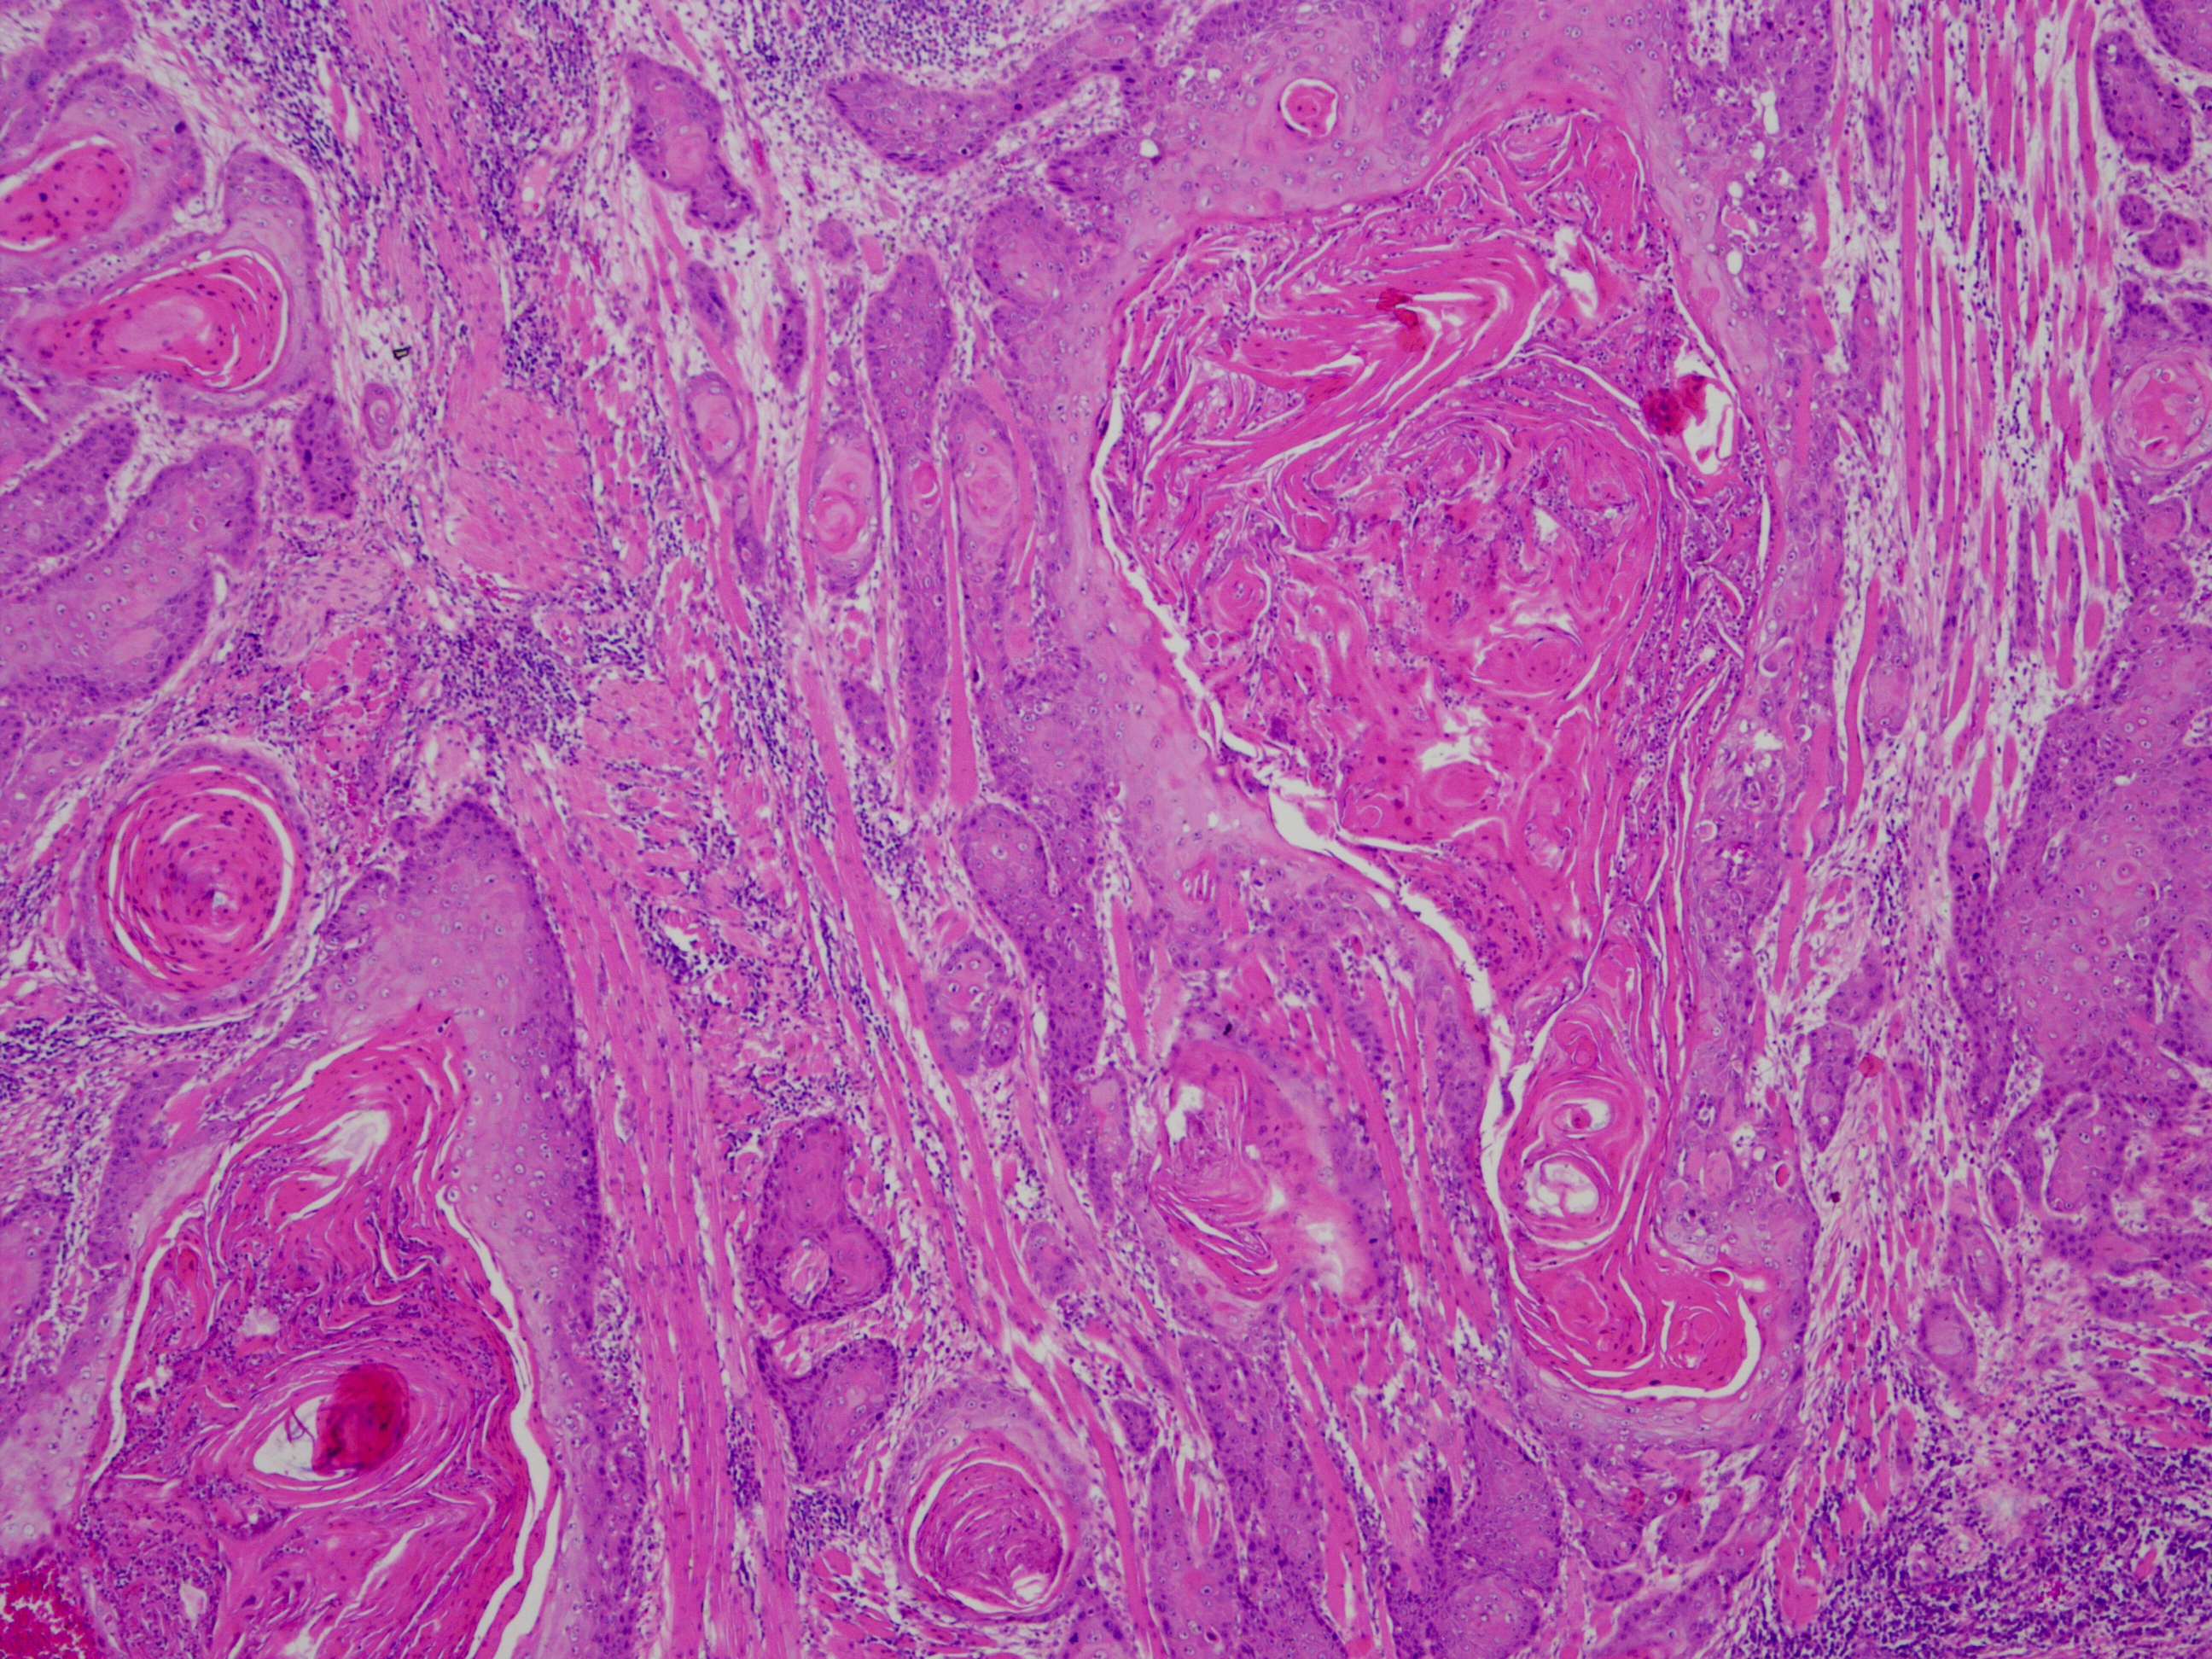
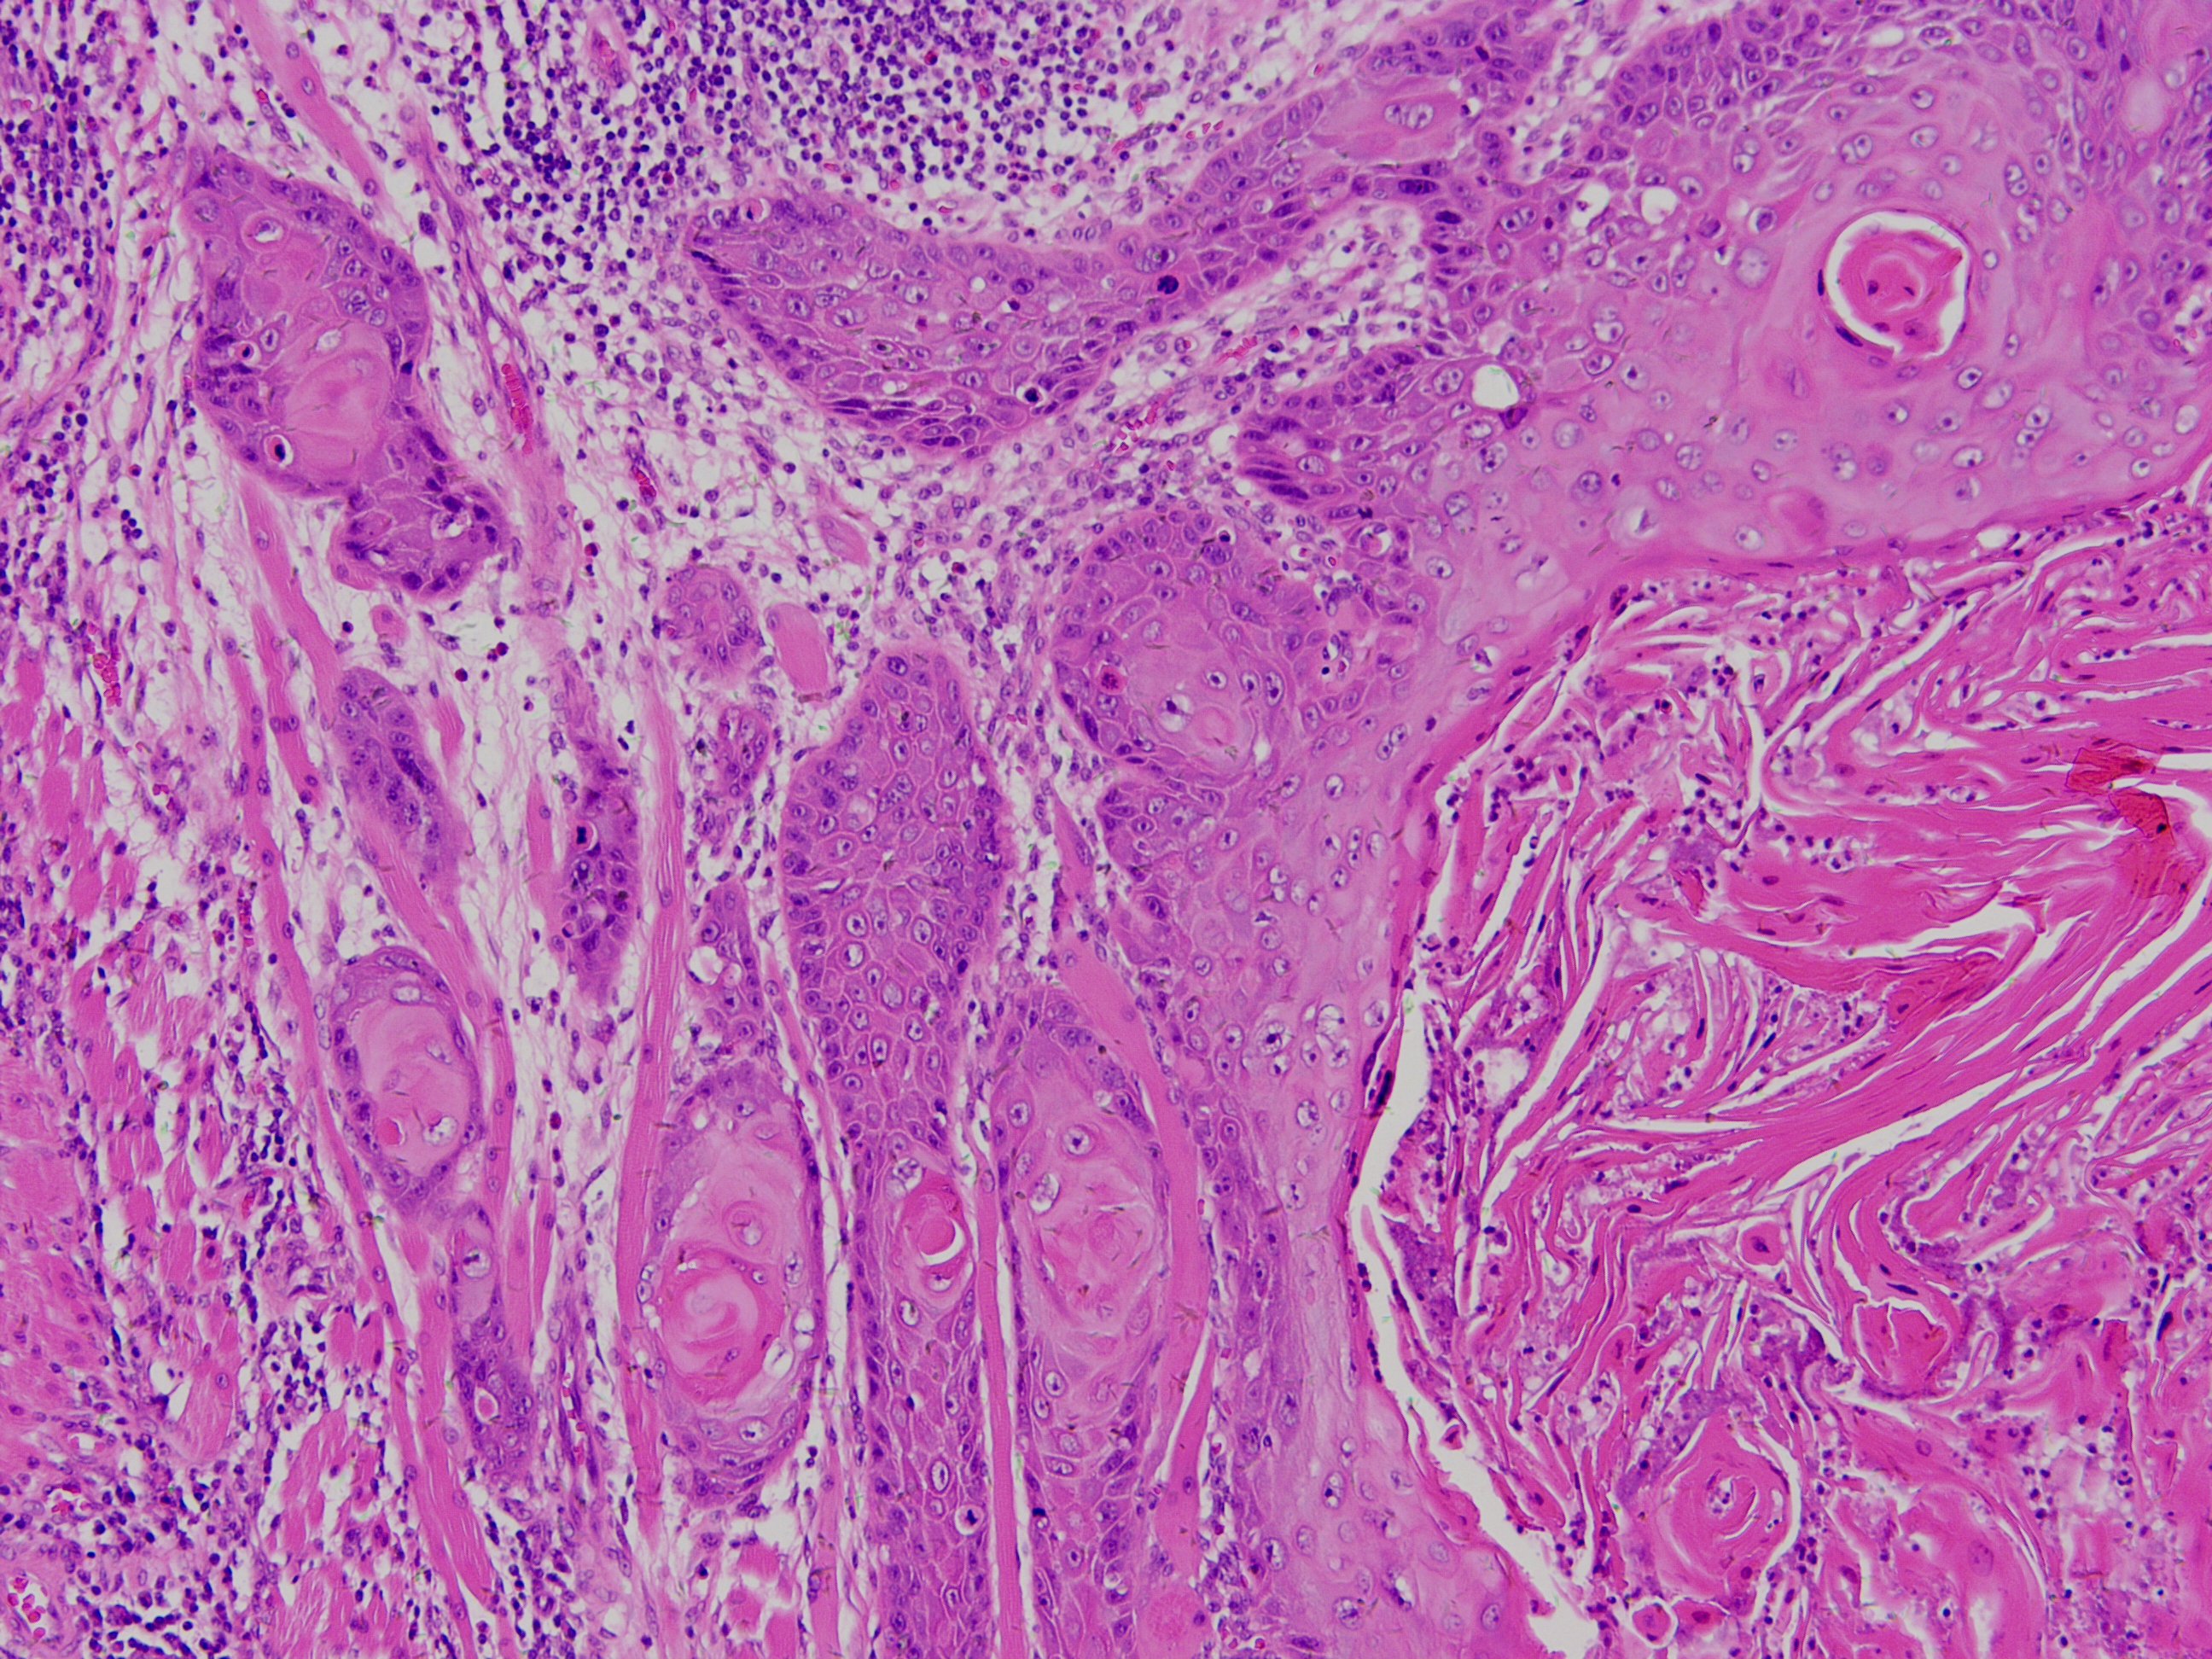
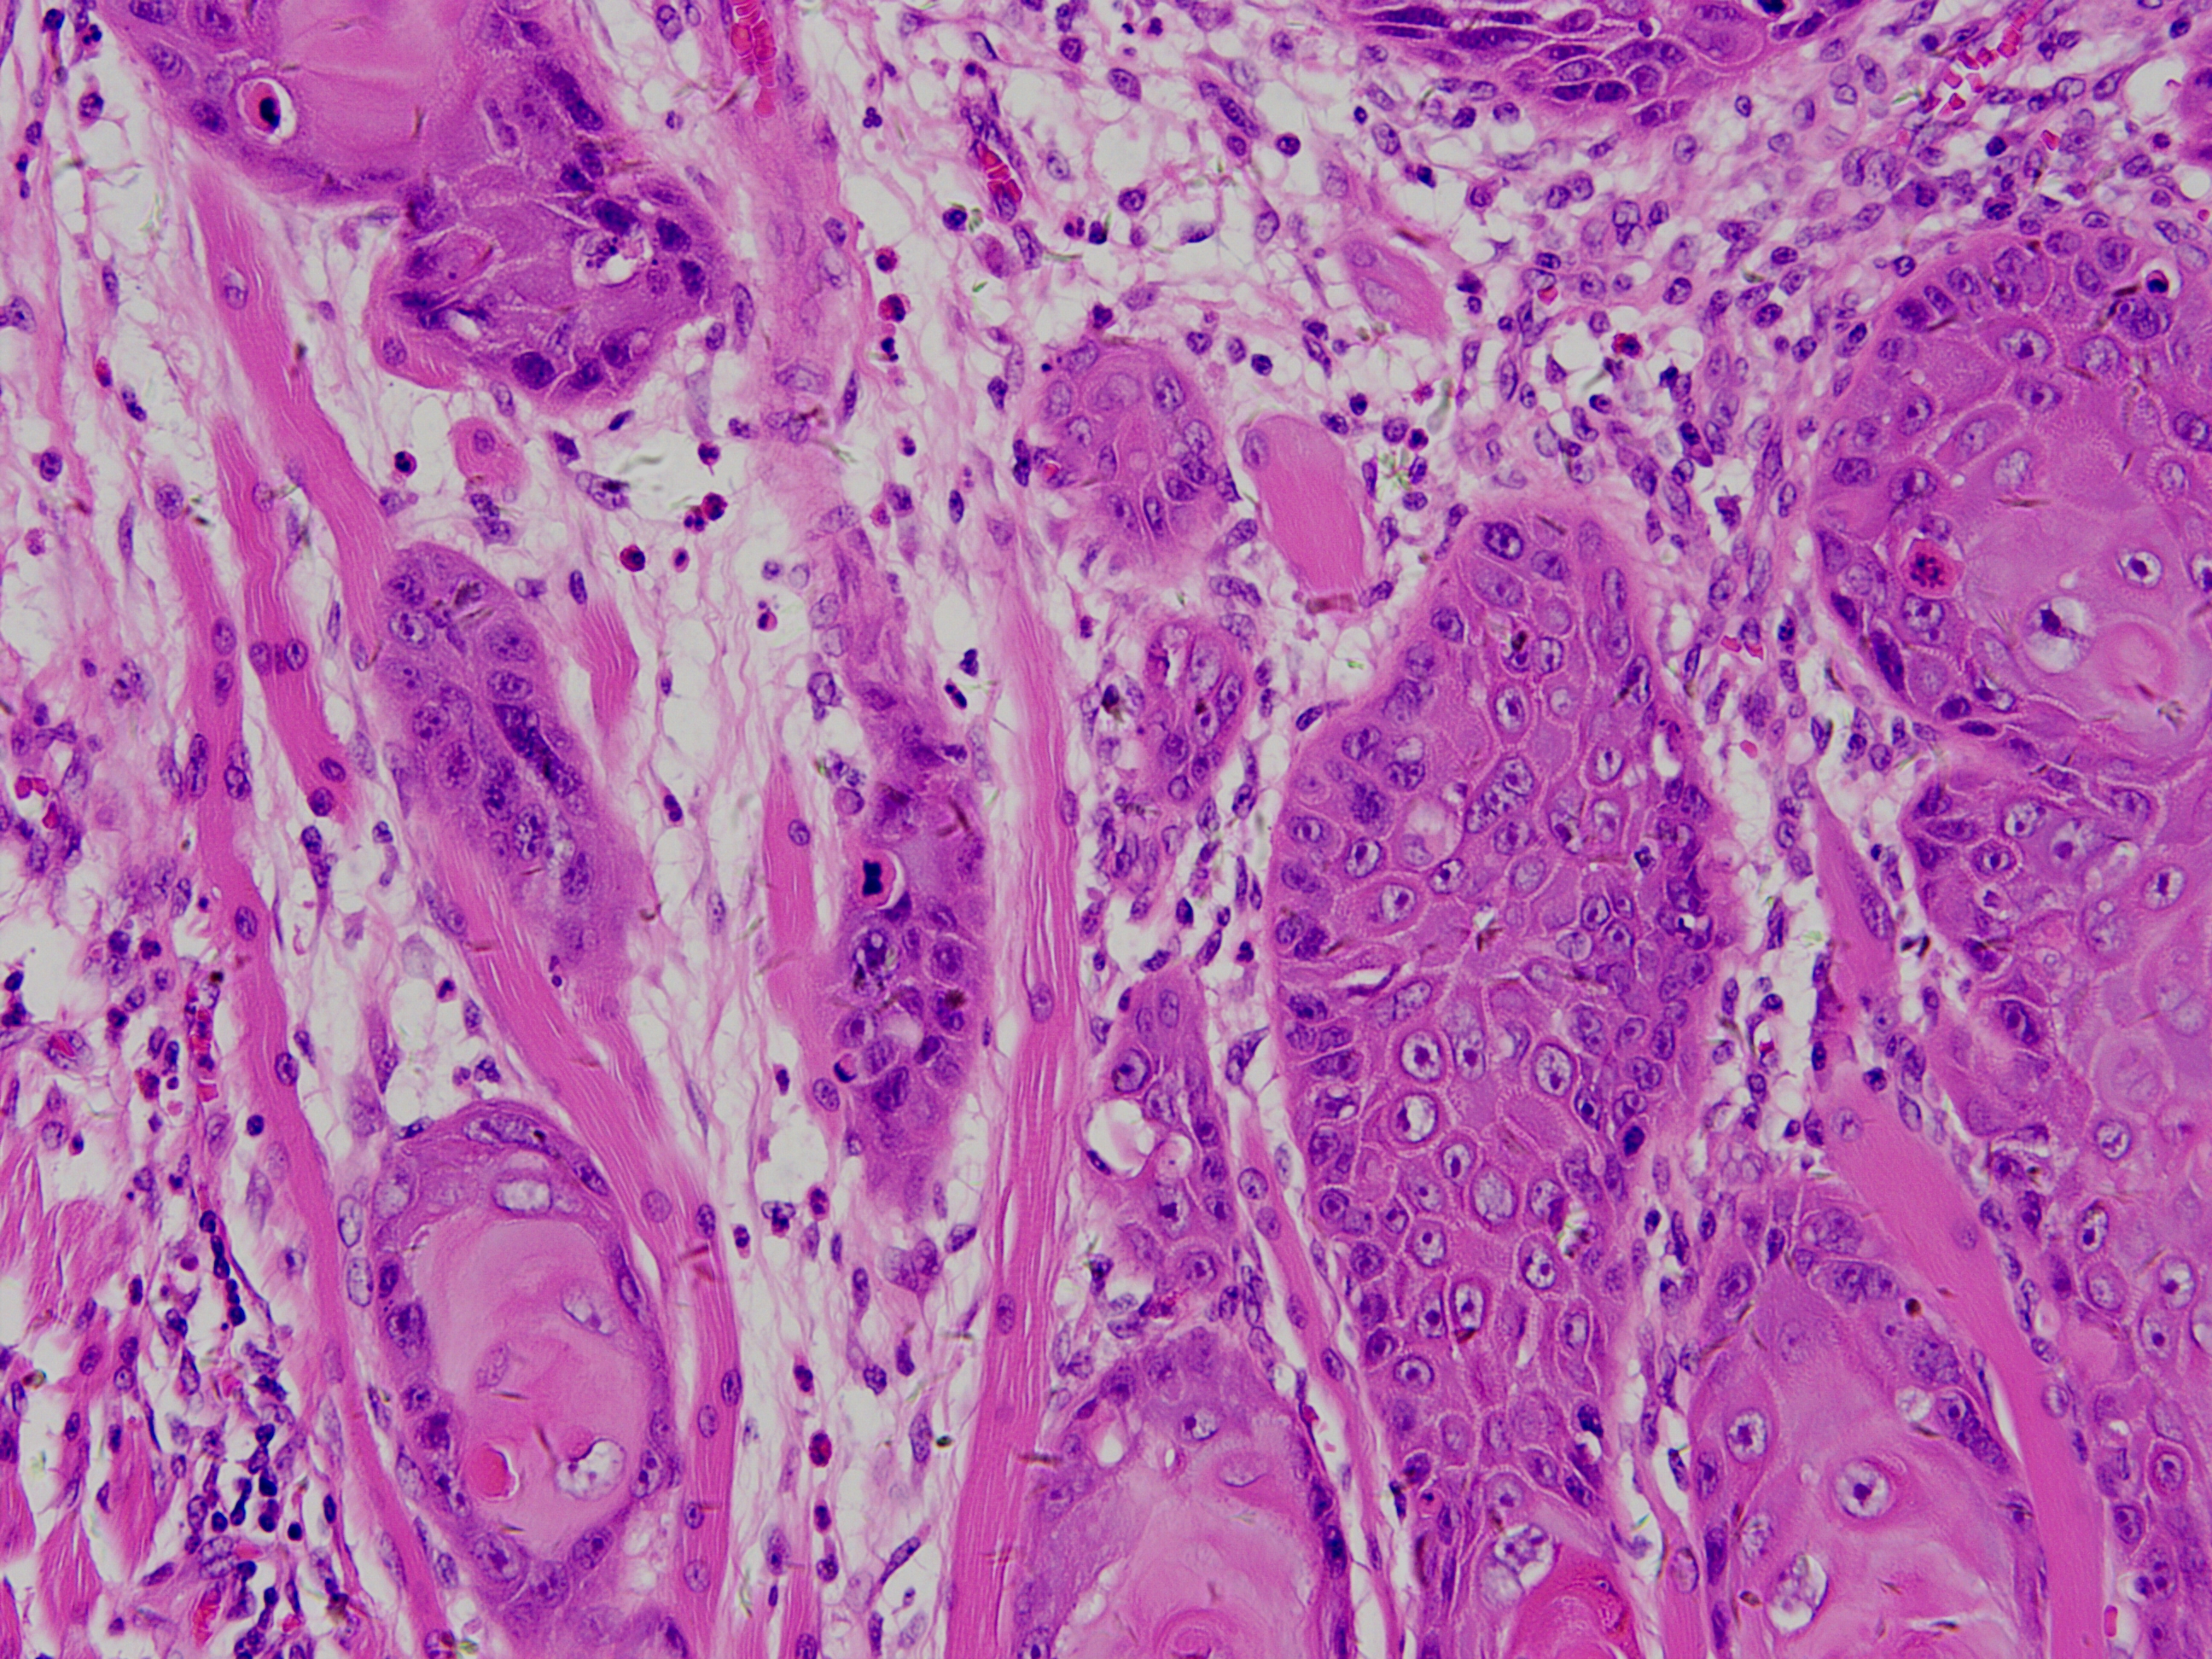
Formalin-fixed, paraffin-embedded tissue from the tongue, stained with H&E; three views of one area from the tumor core with objectives of 4×, 10× and 20×, in that order.
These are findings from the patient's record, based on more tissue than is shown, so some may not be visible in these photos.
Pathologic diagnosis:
Well differentiated squamous cell carcinoma (G1).
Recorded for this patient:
Recorded findings include perineural invasion. No evidence of vascular invasion or metastasis to head and neck lymph nodes is recorded. The resection margin was negative.